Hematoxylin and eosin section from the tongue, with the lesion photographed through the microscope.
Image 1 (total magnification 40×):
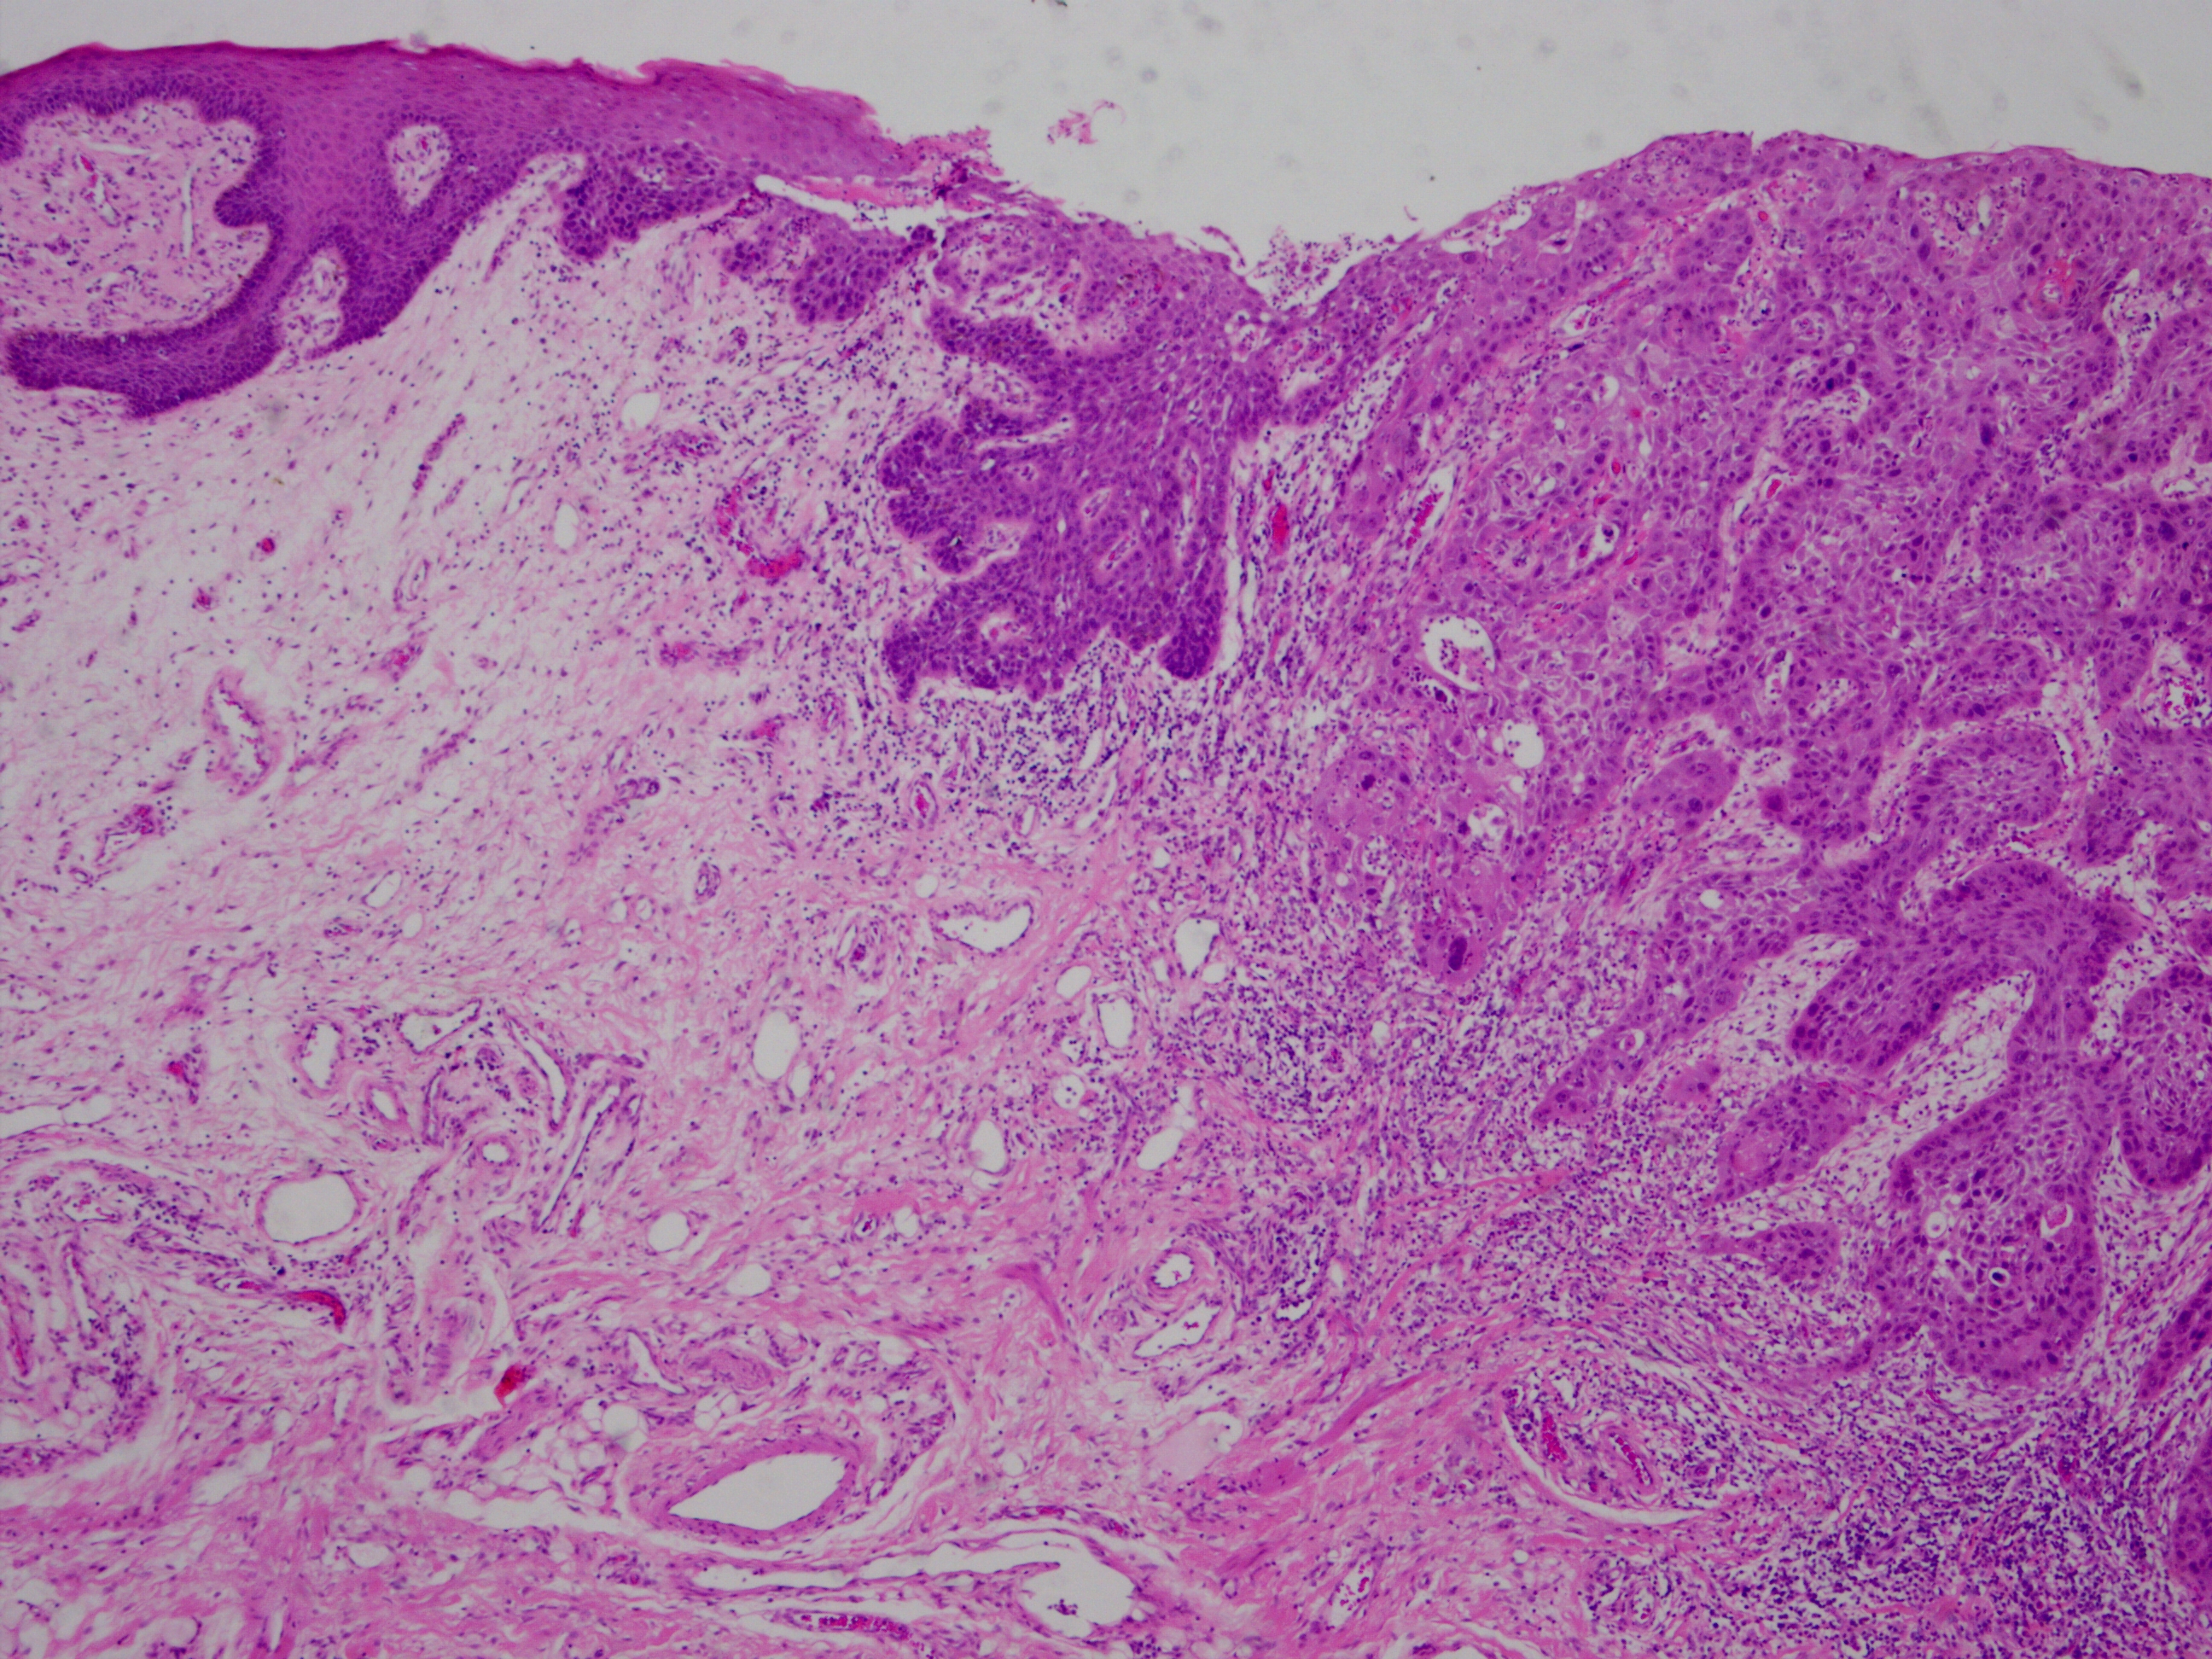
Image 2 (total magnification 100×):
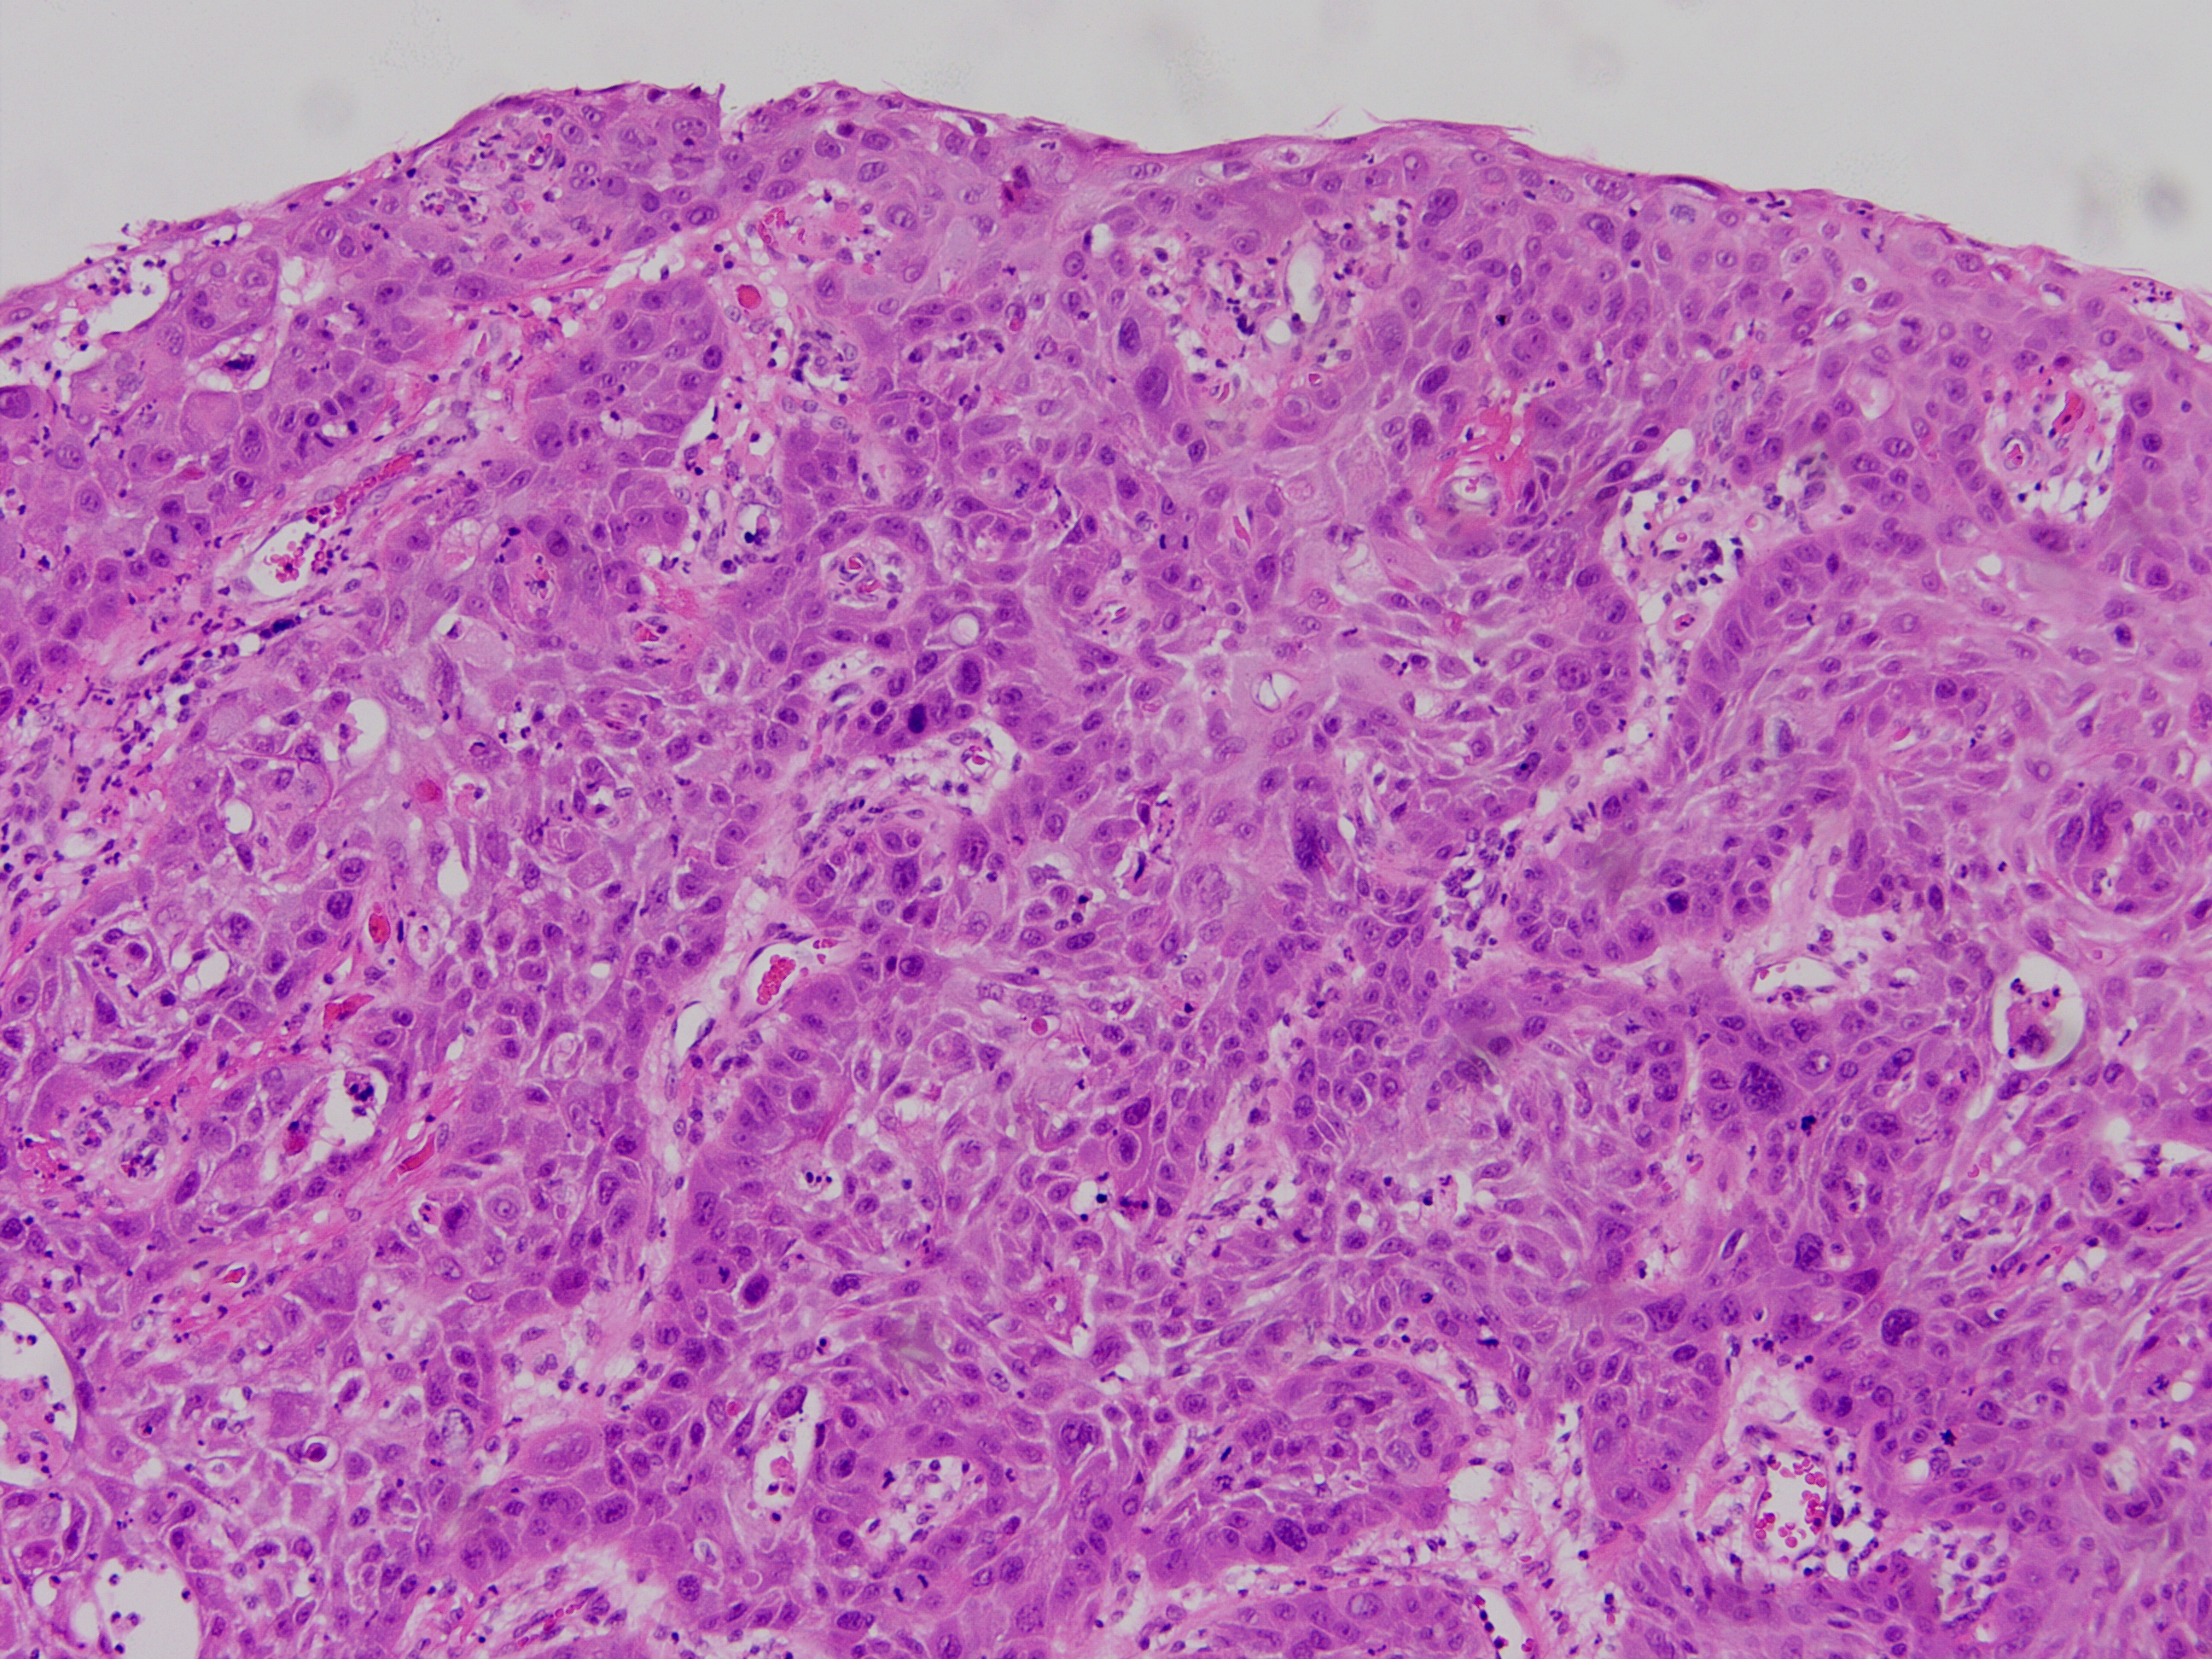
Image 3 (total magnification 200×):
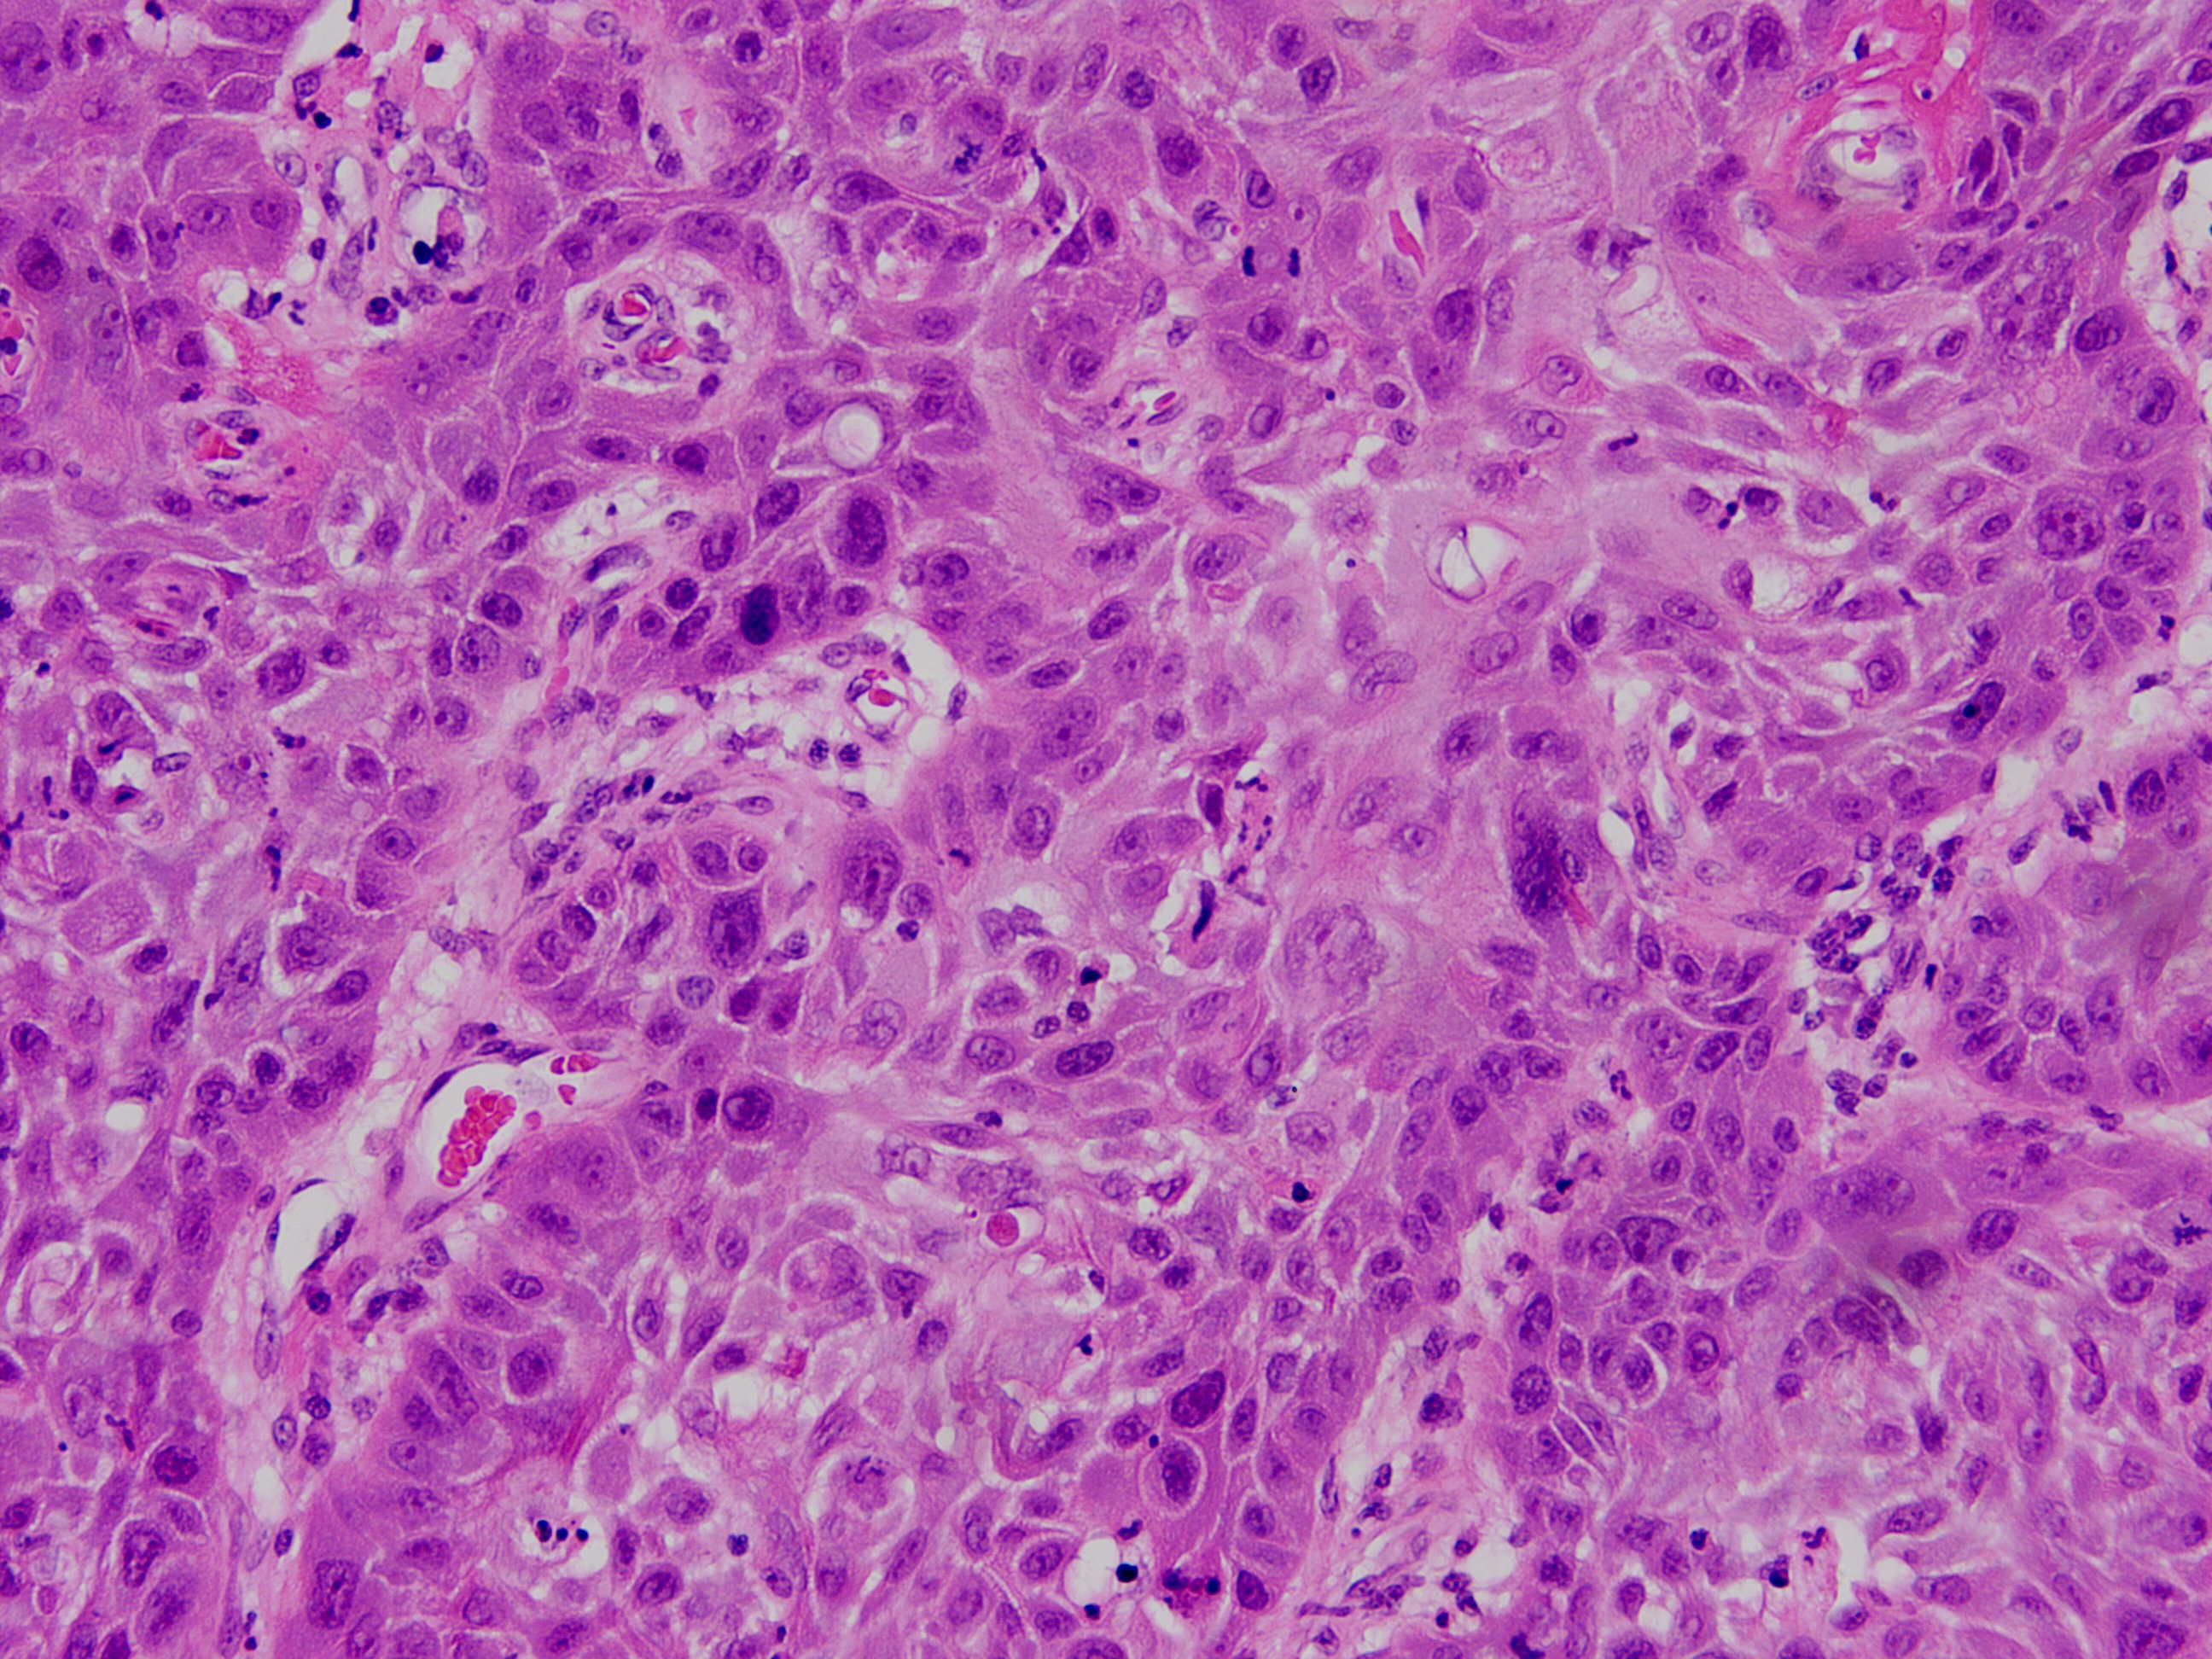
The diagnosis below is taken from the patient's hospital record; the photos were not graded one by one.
Diagnosis: squamous cell carcinoma
Histologic grade: moderately differentiated